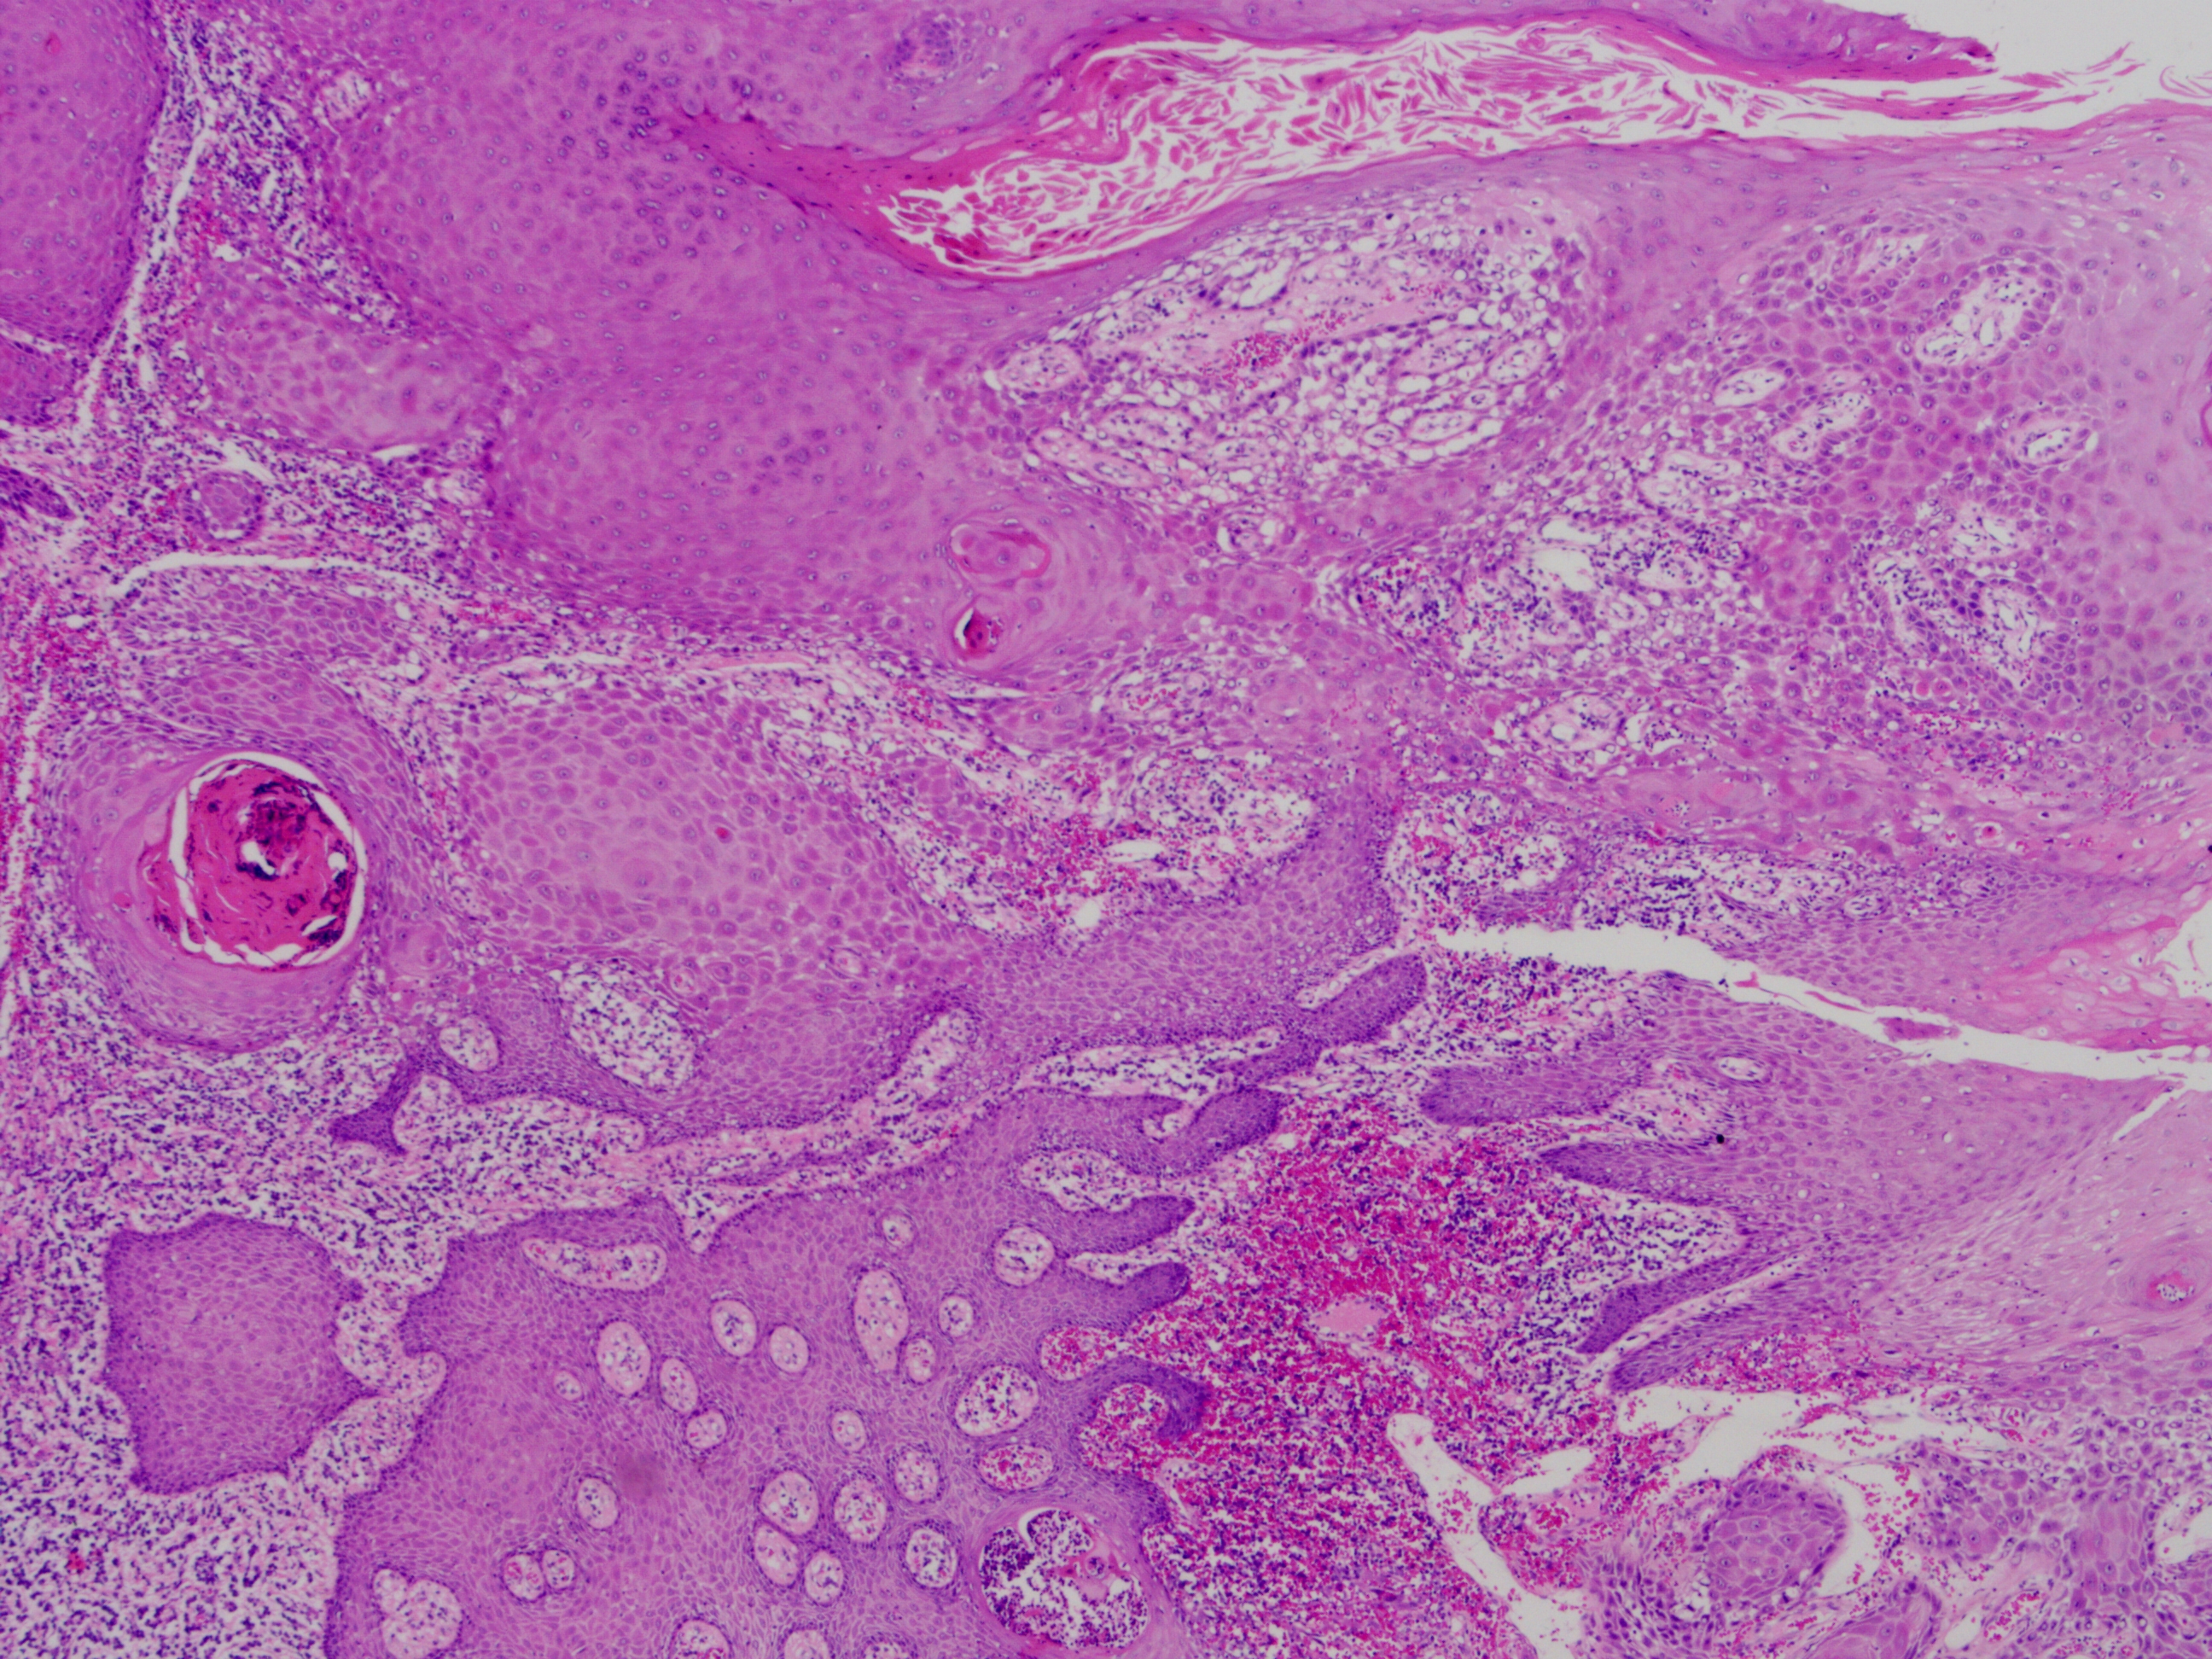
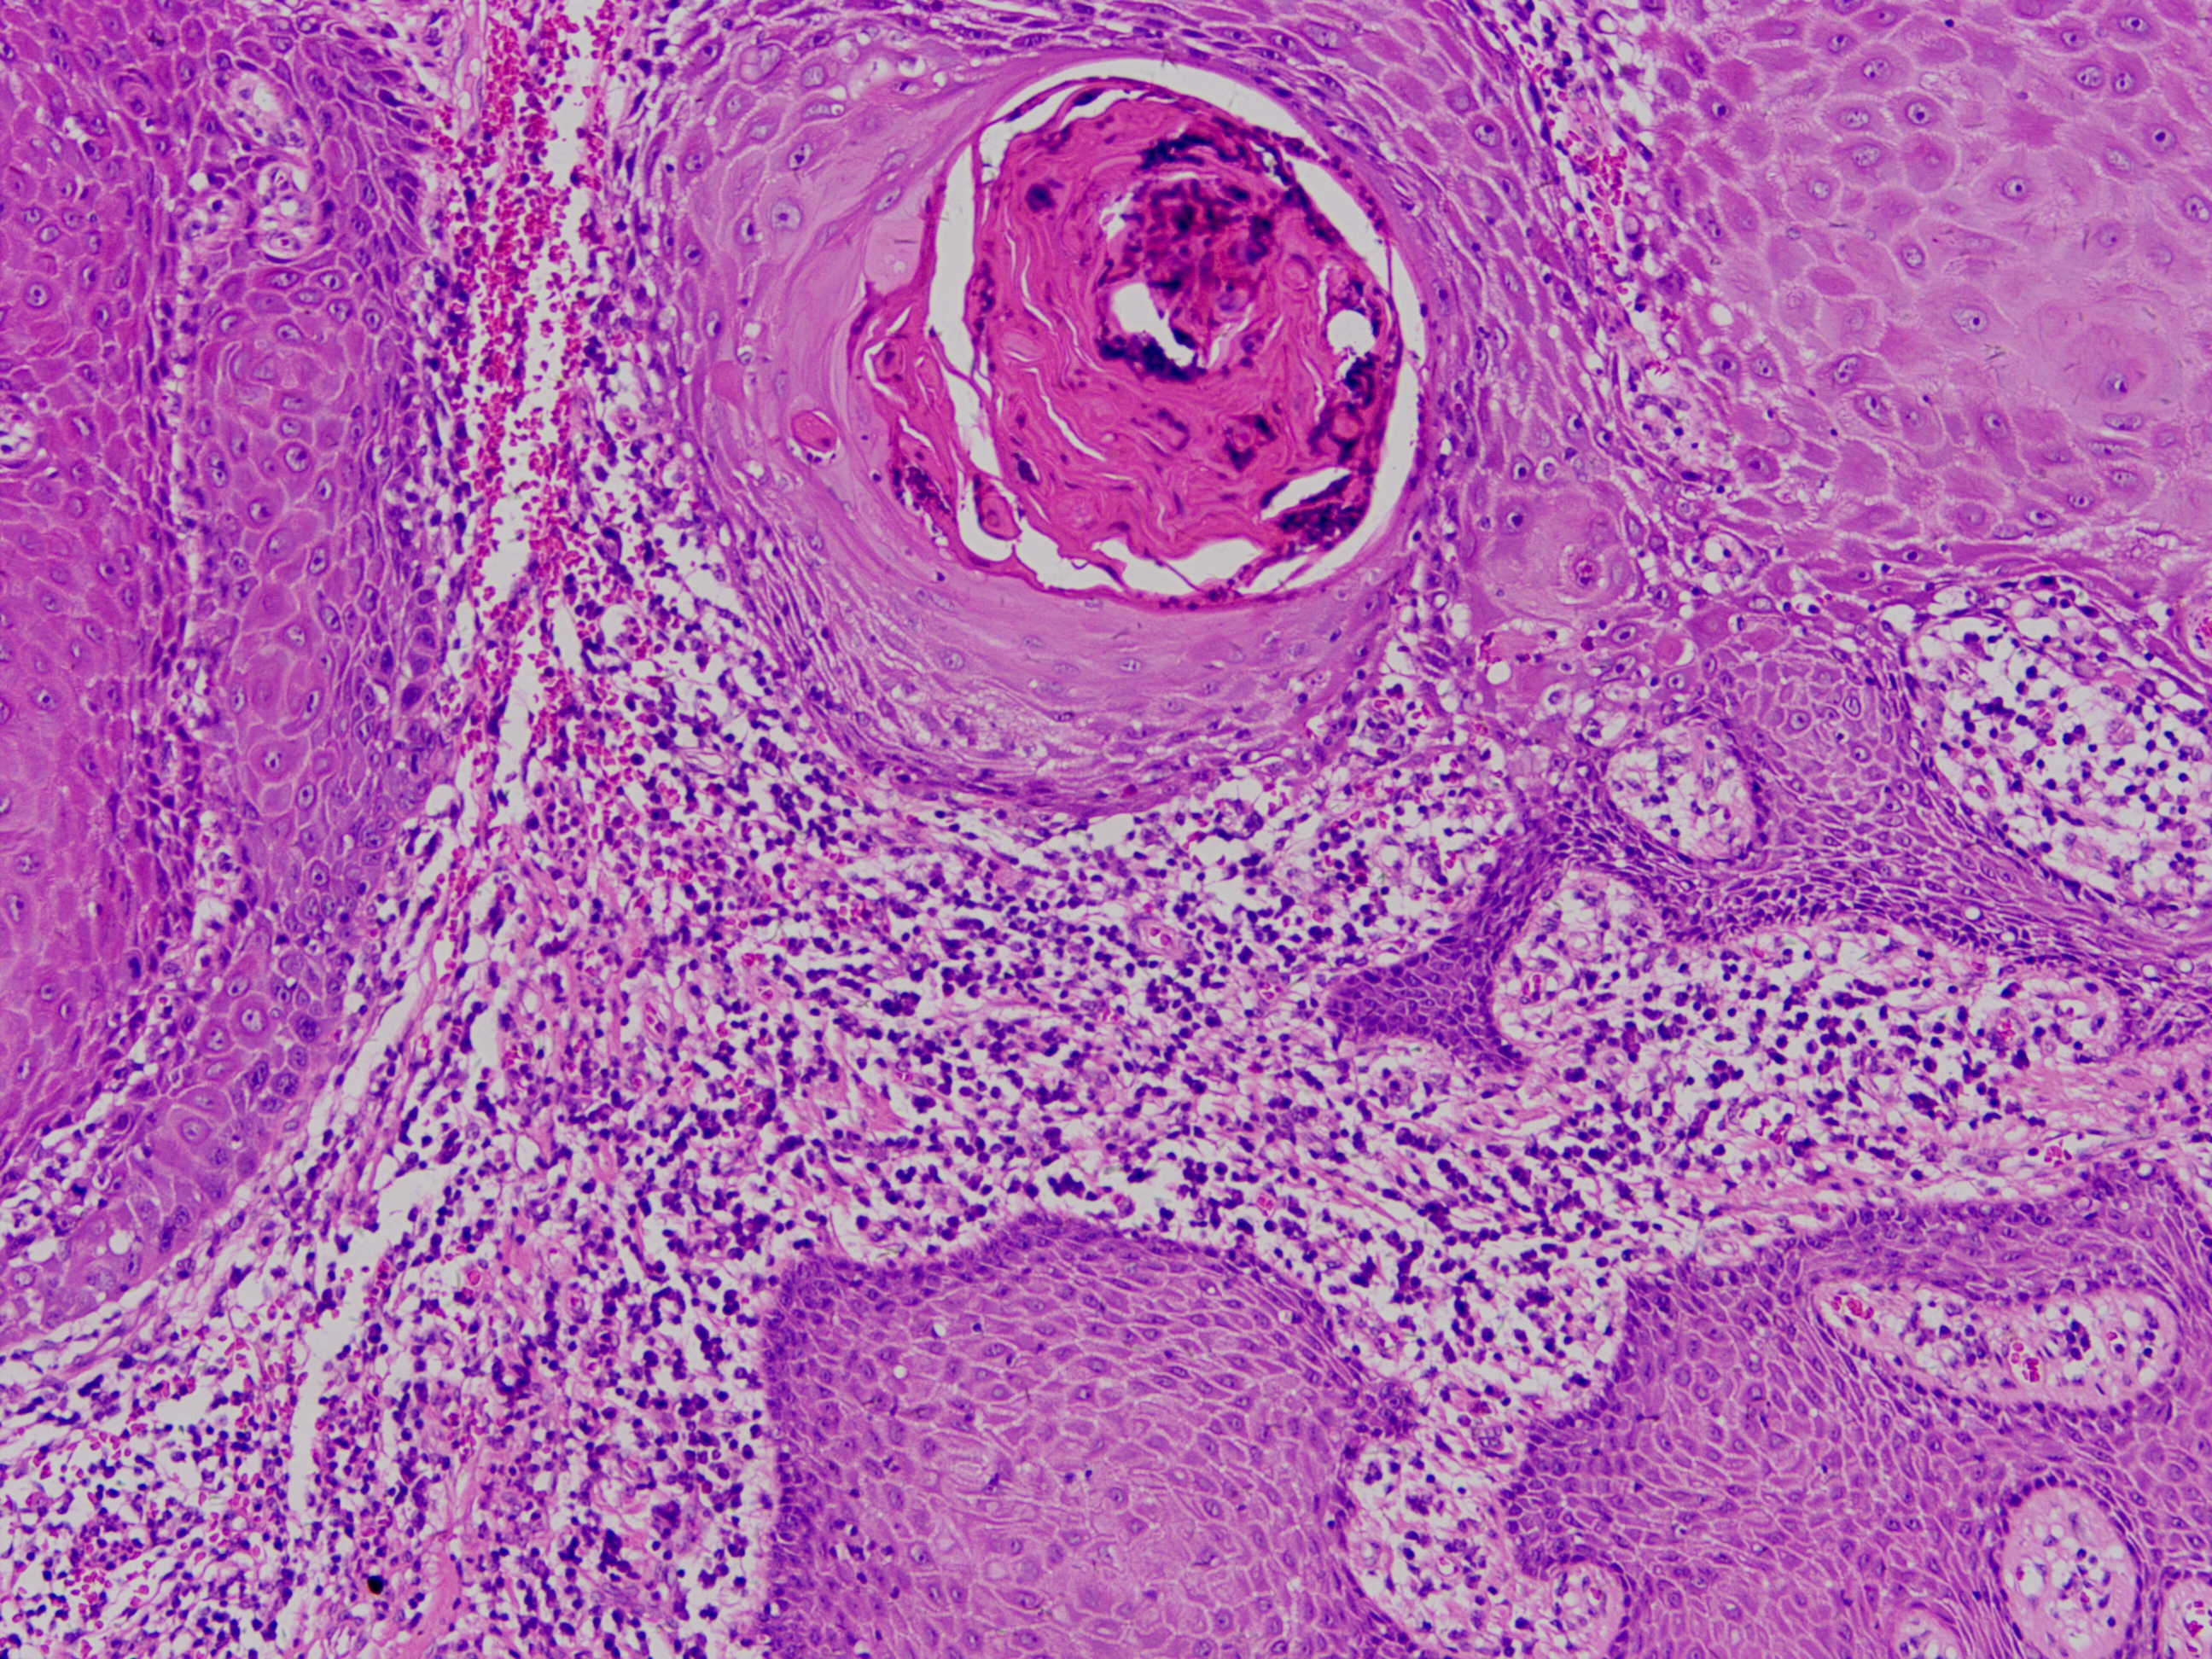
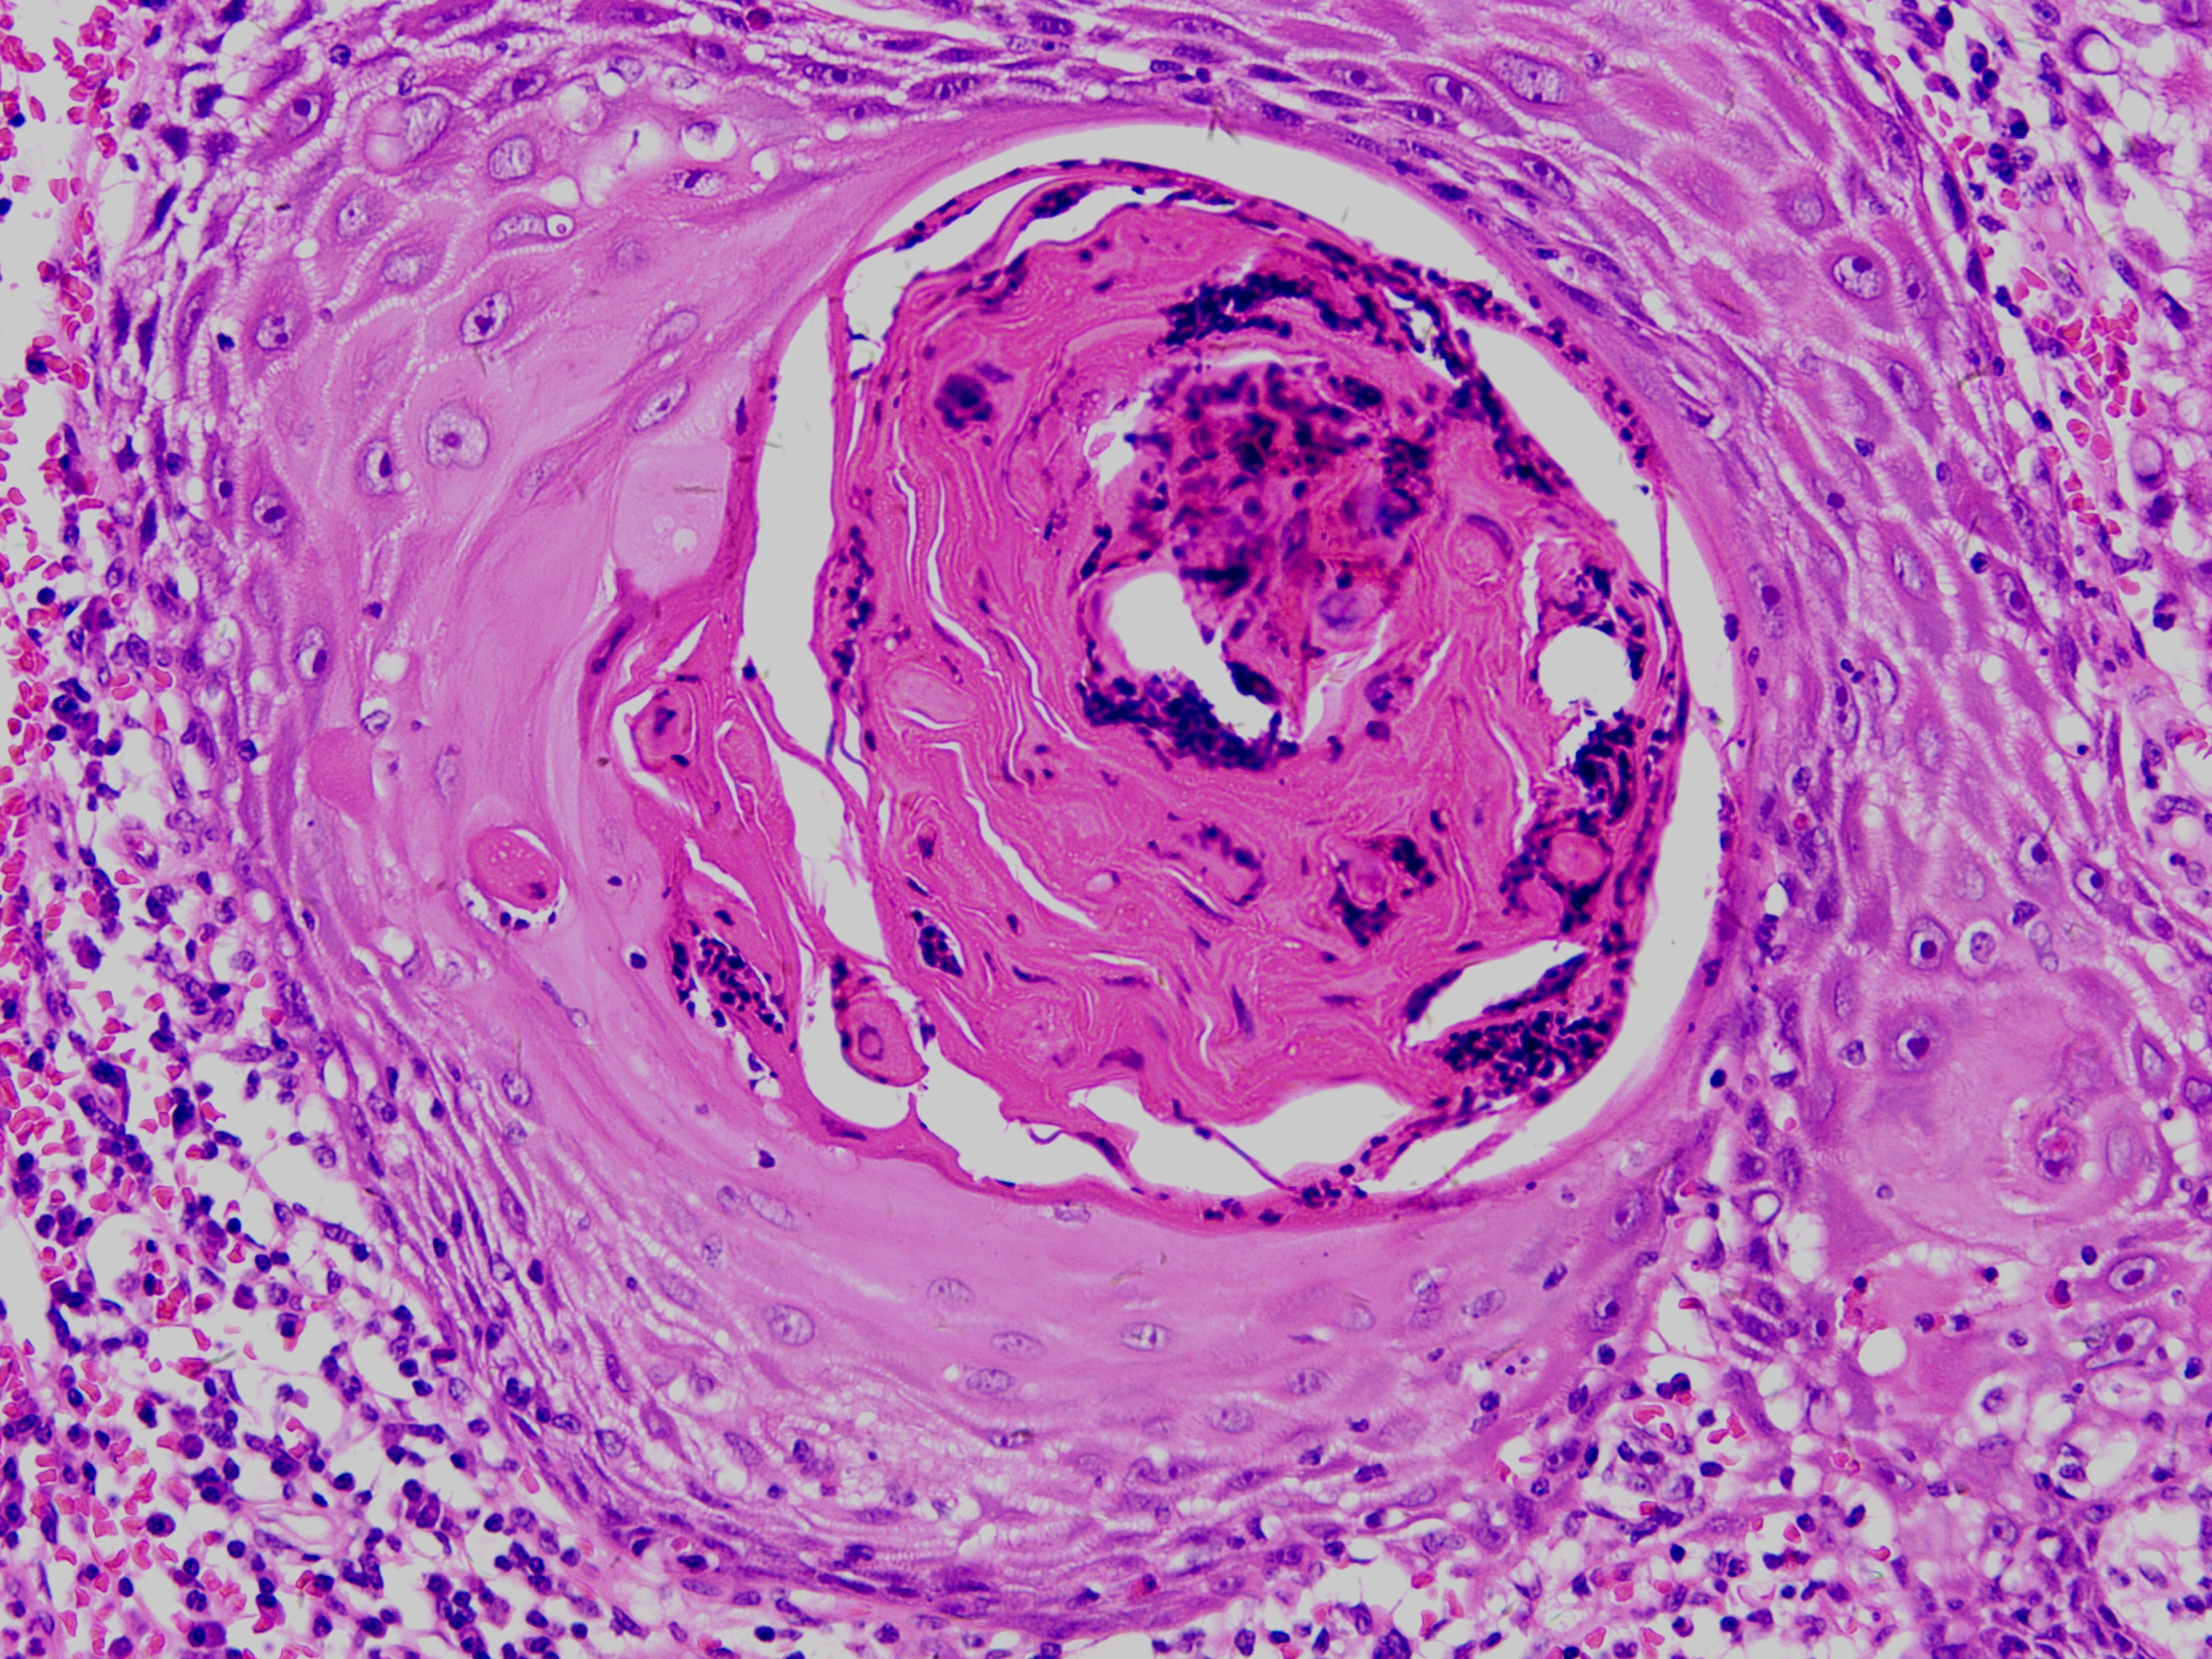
H&E-stained tissue from a patient who had surgery for a lesion of the gingiva or jaw. The photos show the tumor at total magnifications of 40×, 100× and 200×, in that order.
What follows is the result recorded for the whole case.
The patient's tumor was reported as well differentiated squamous cell carcinoma (G1).